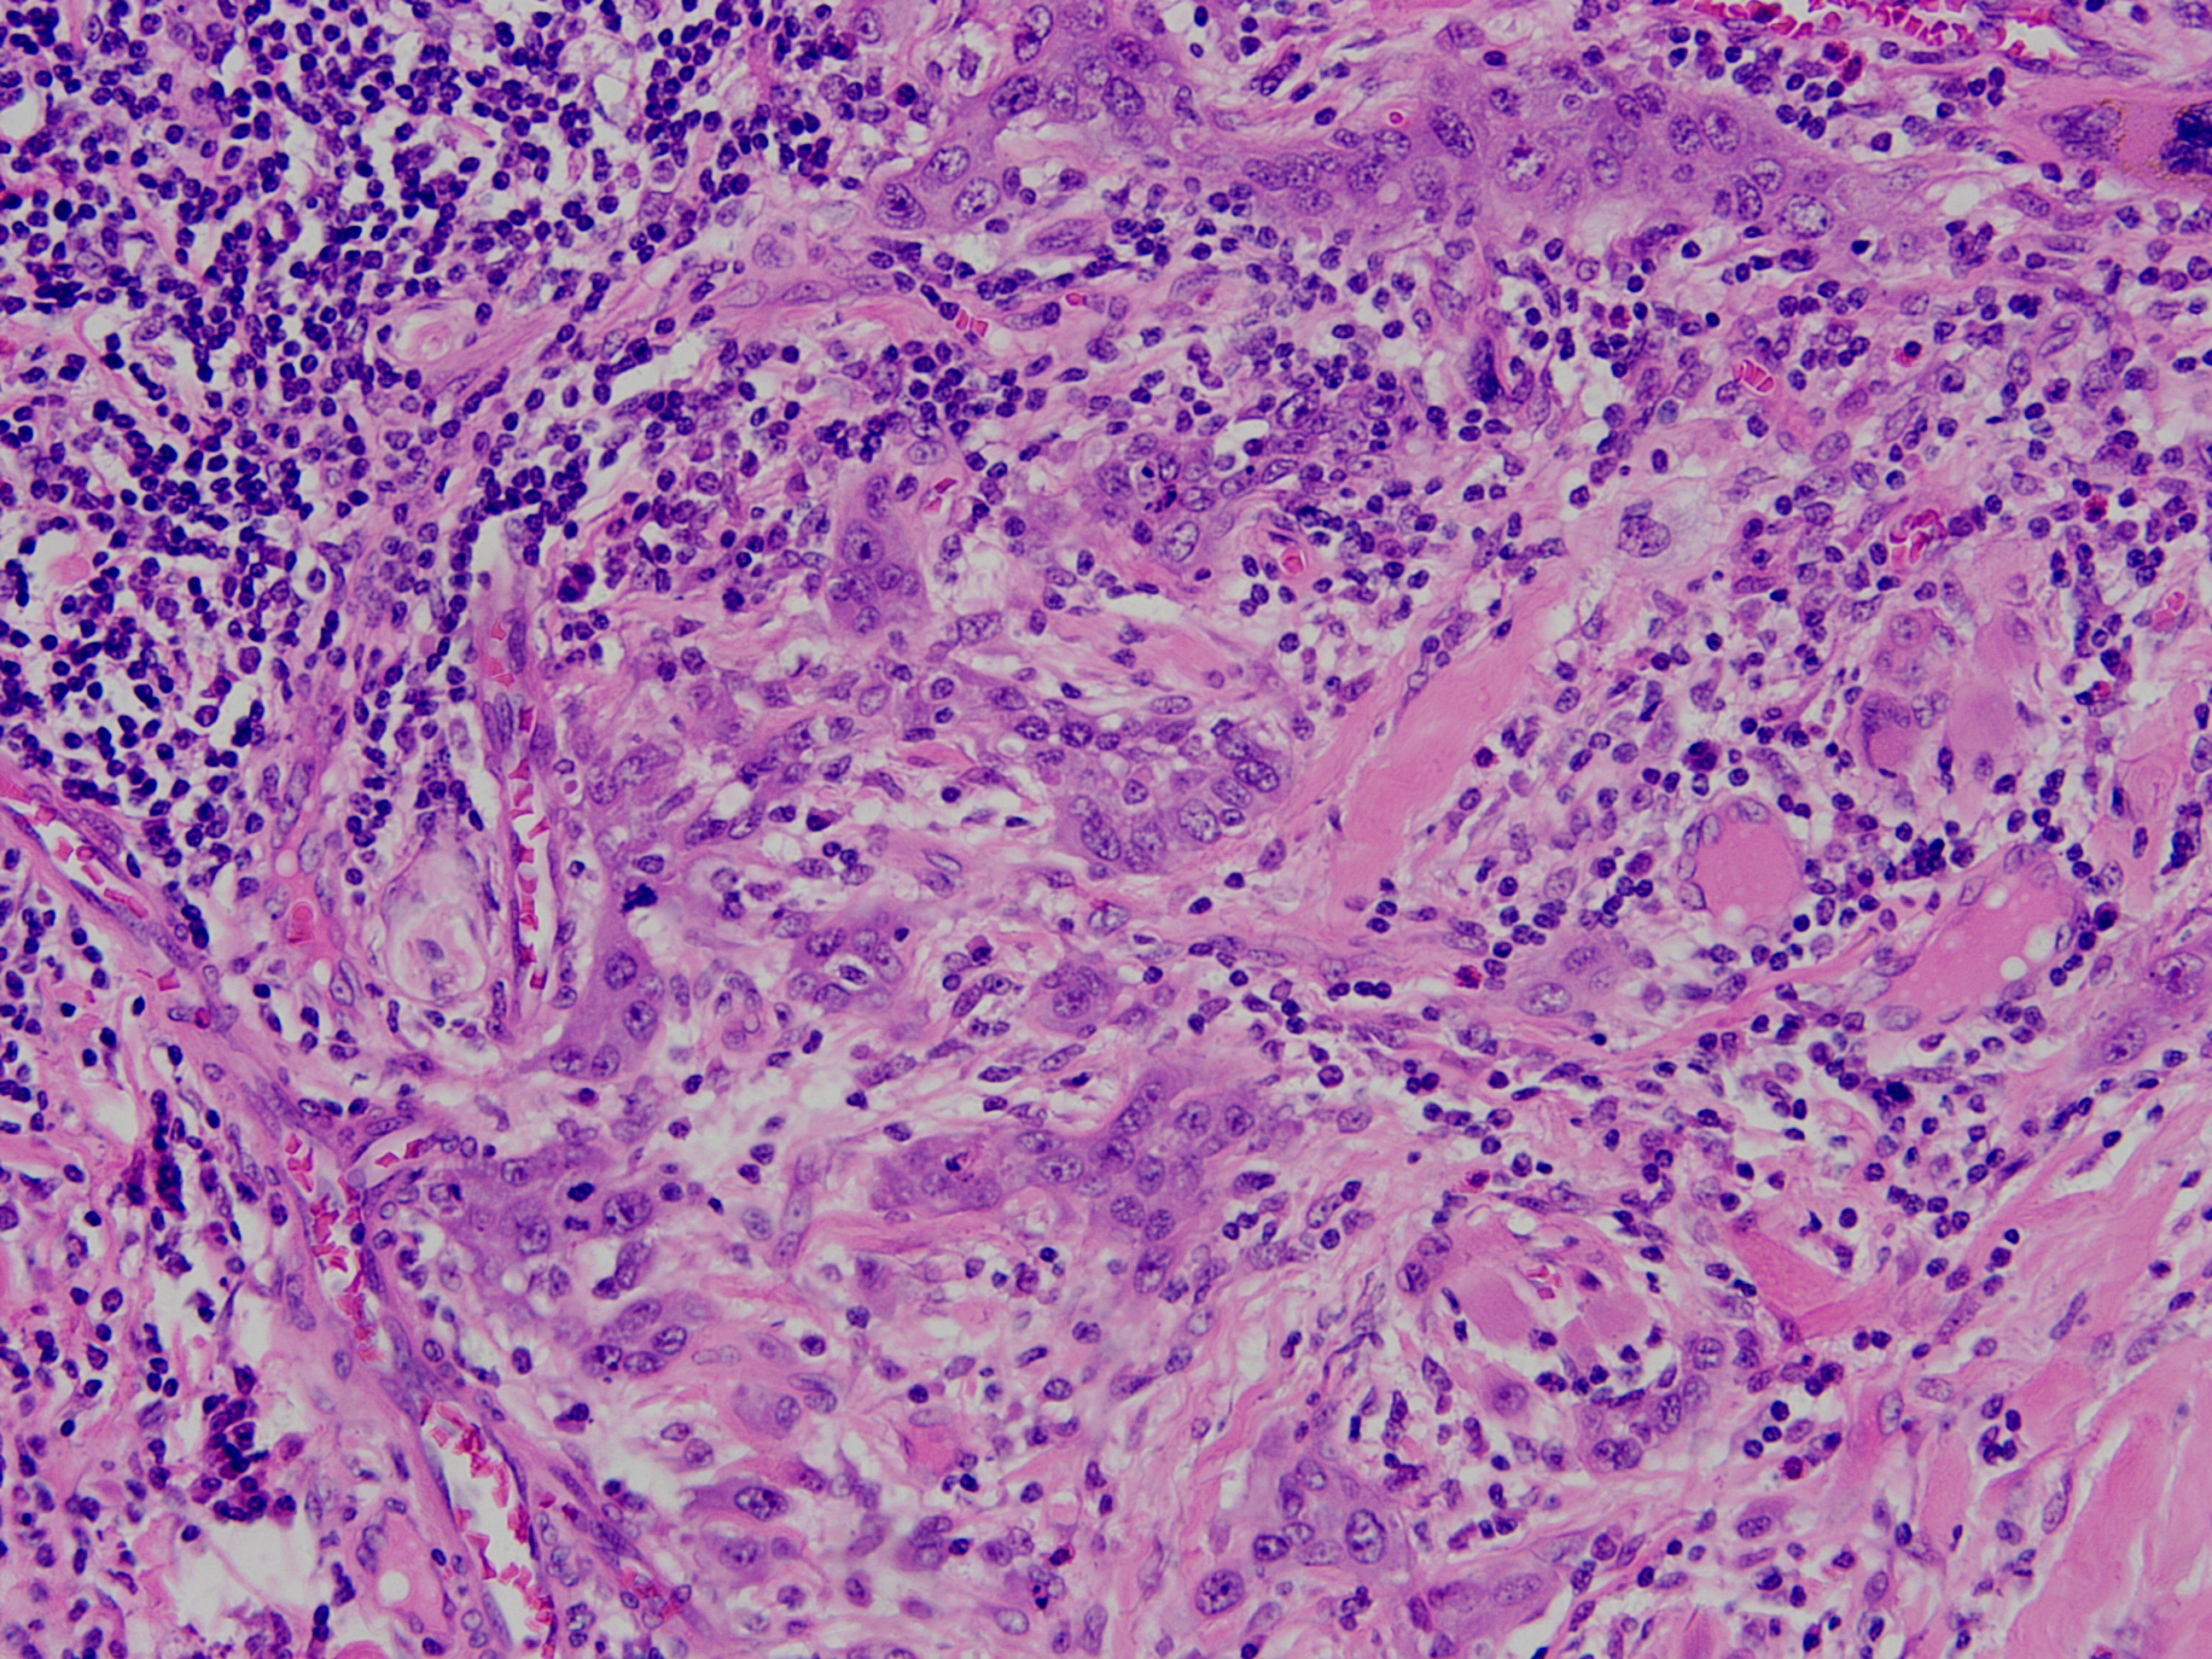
View 1: 20× objective.
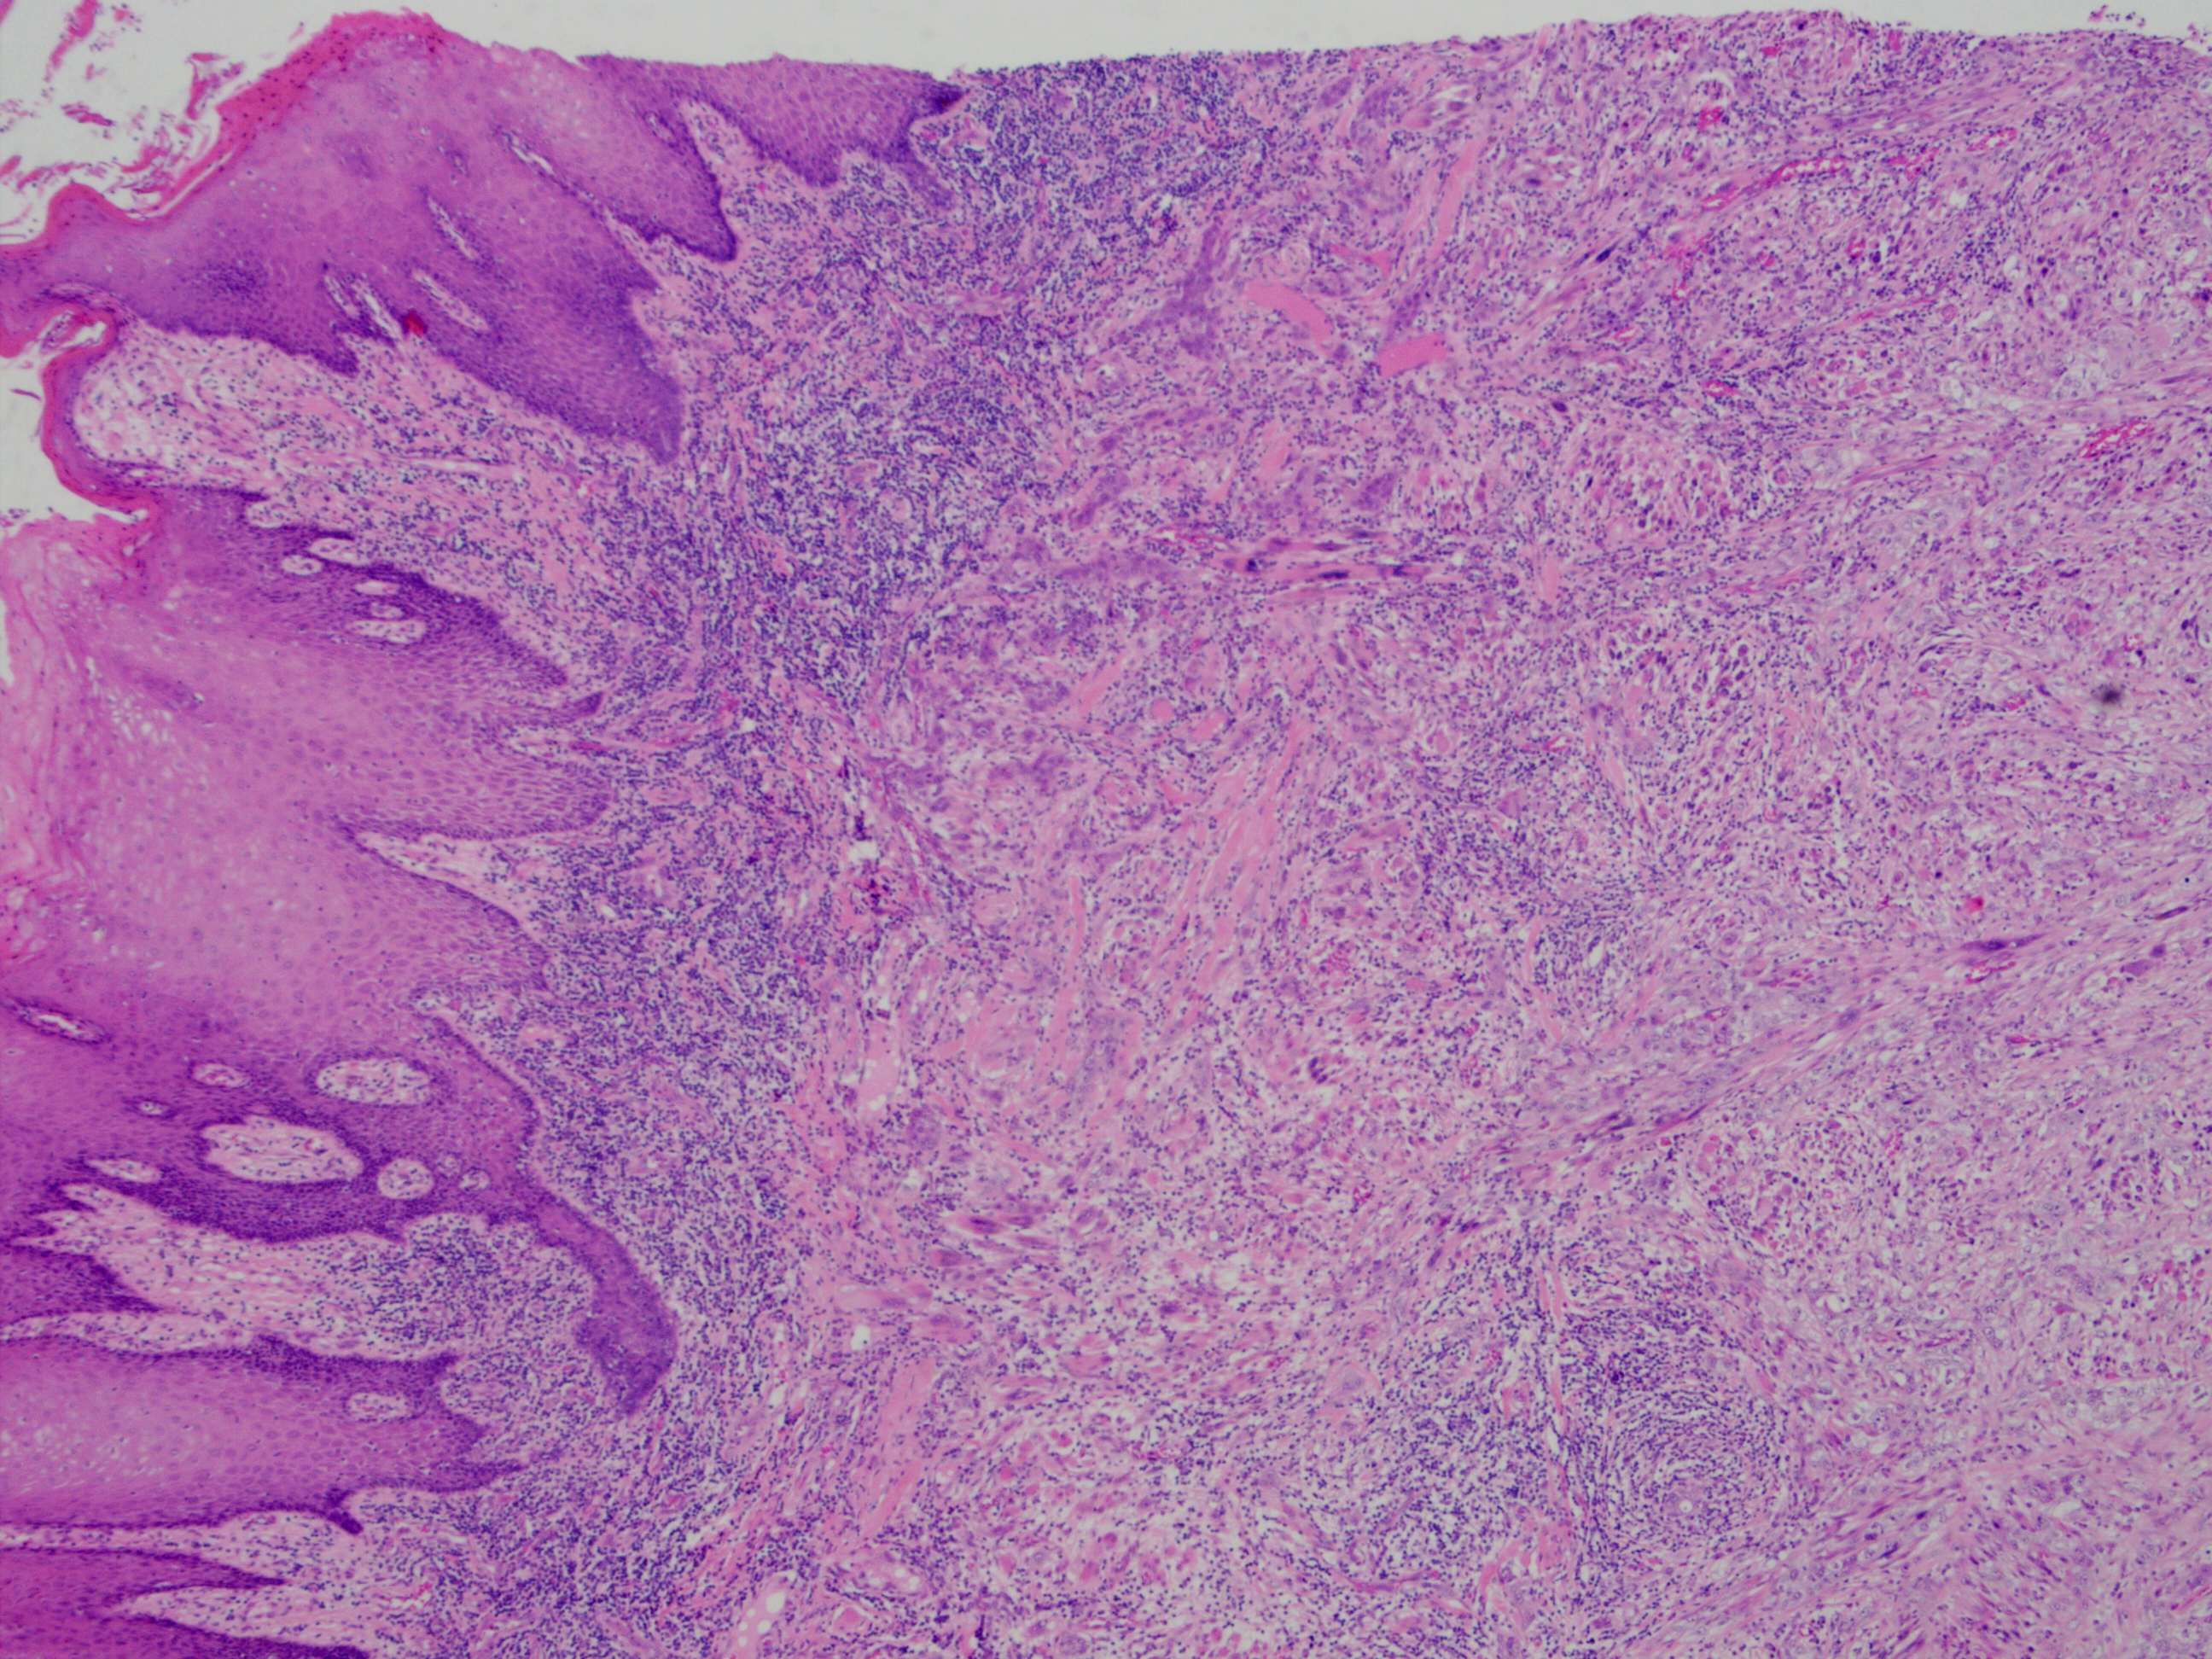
View 2: 4× objective.
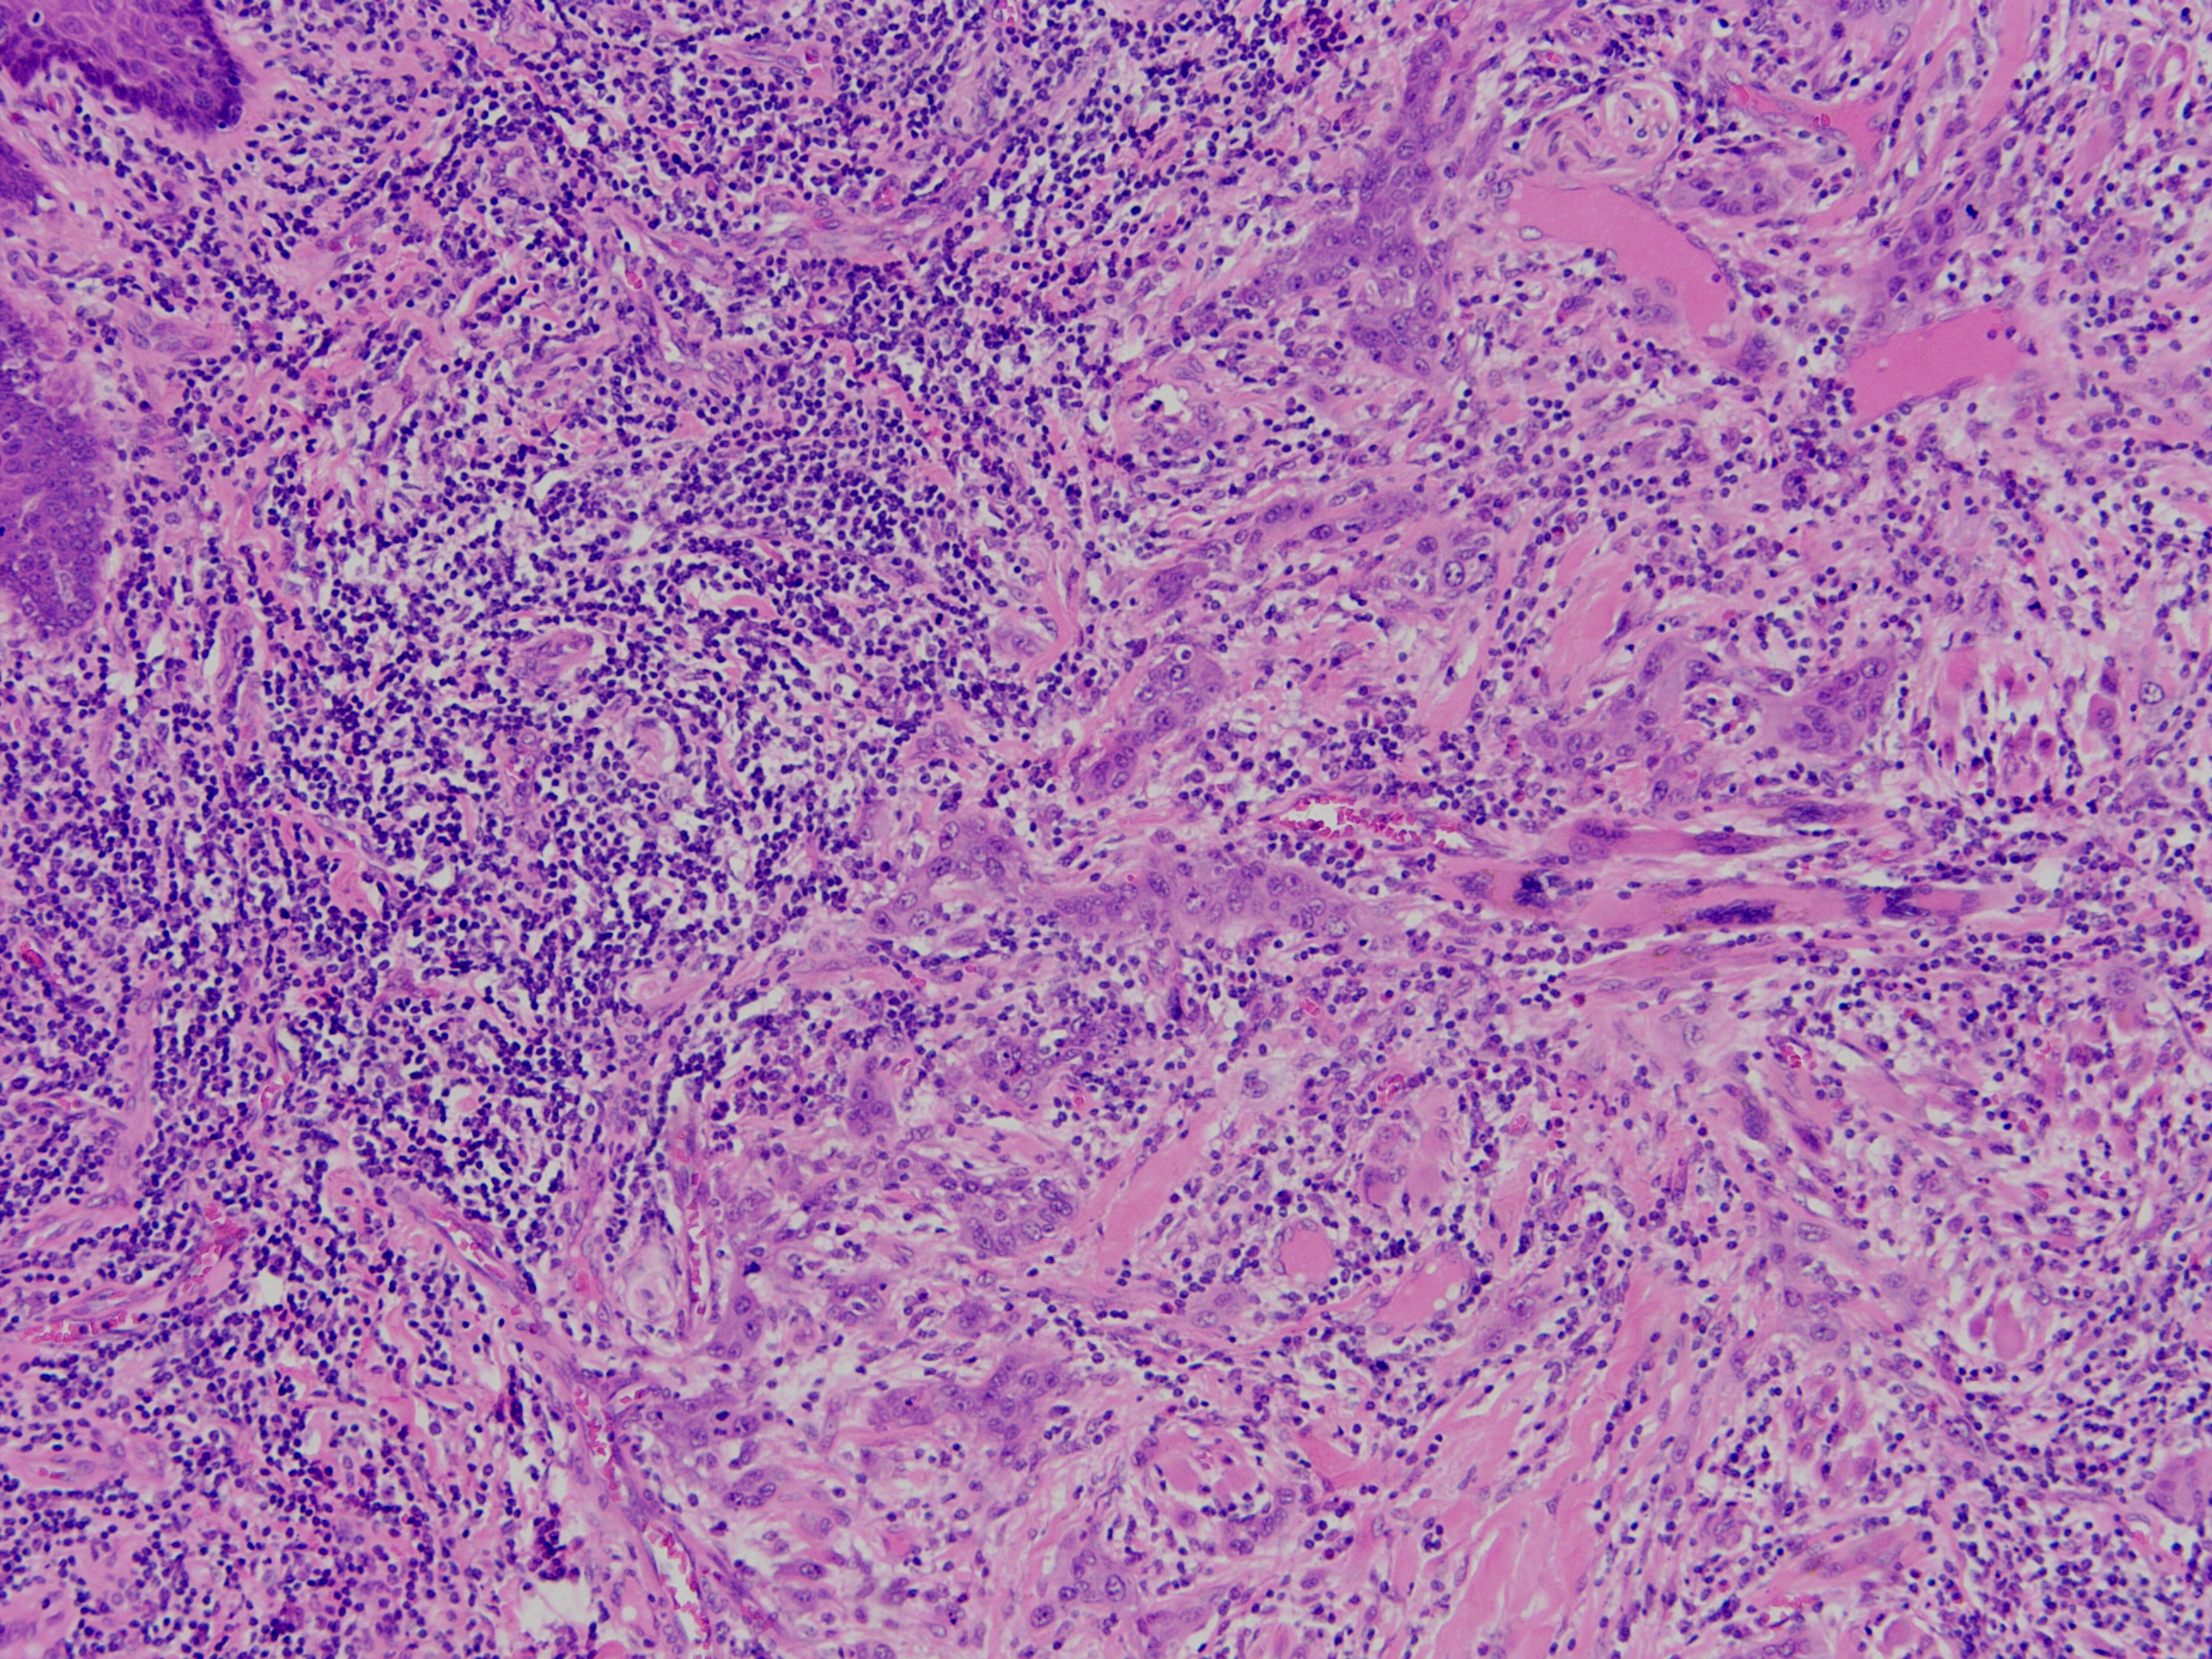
View 3: 10× objective.
H&E-stained tissue from a patient who had surgery for a lesion of the tongue. The photos show the tumor.
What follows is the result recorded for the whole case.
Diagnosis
Oral squamous cell carcinoma, moderately differentiated.